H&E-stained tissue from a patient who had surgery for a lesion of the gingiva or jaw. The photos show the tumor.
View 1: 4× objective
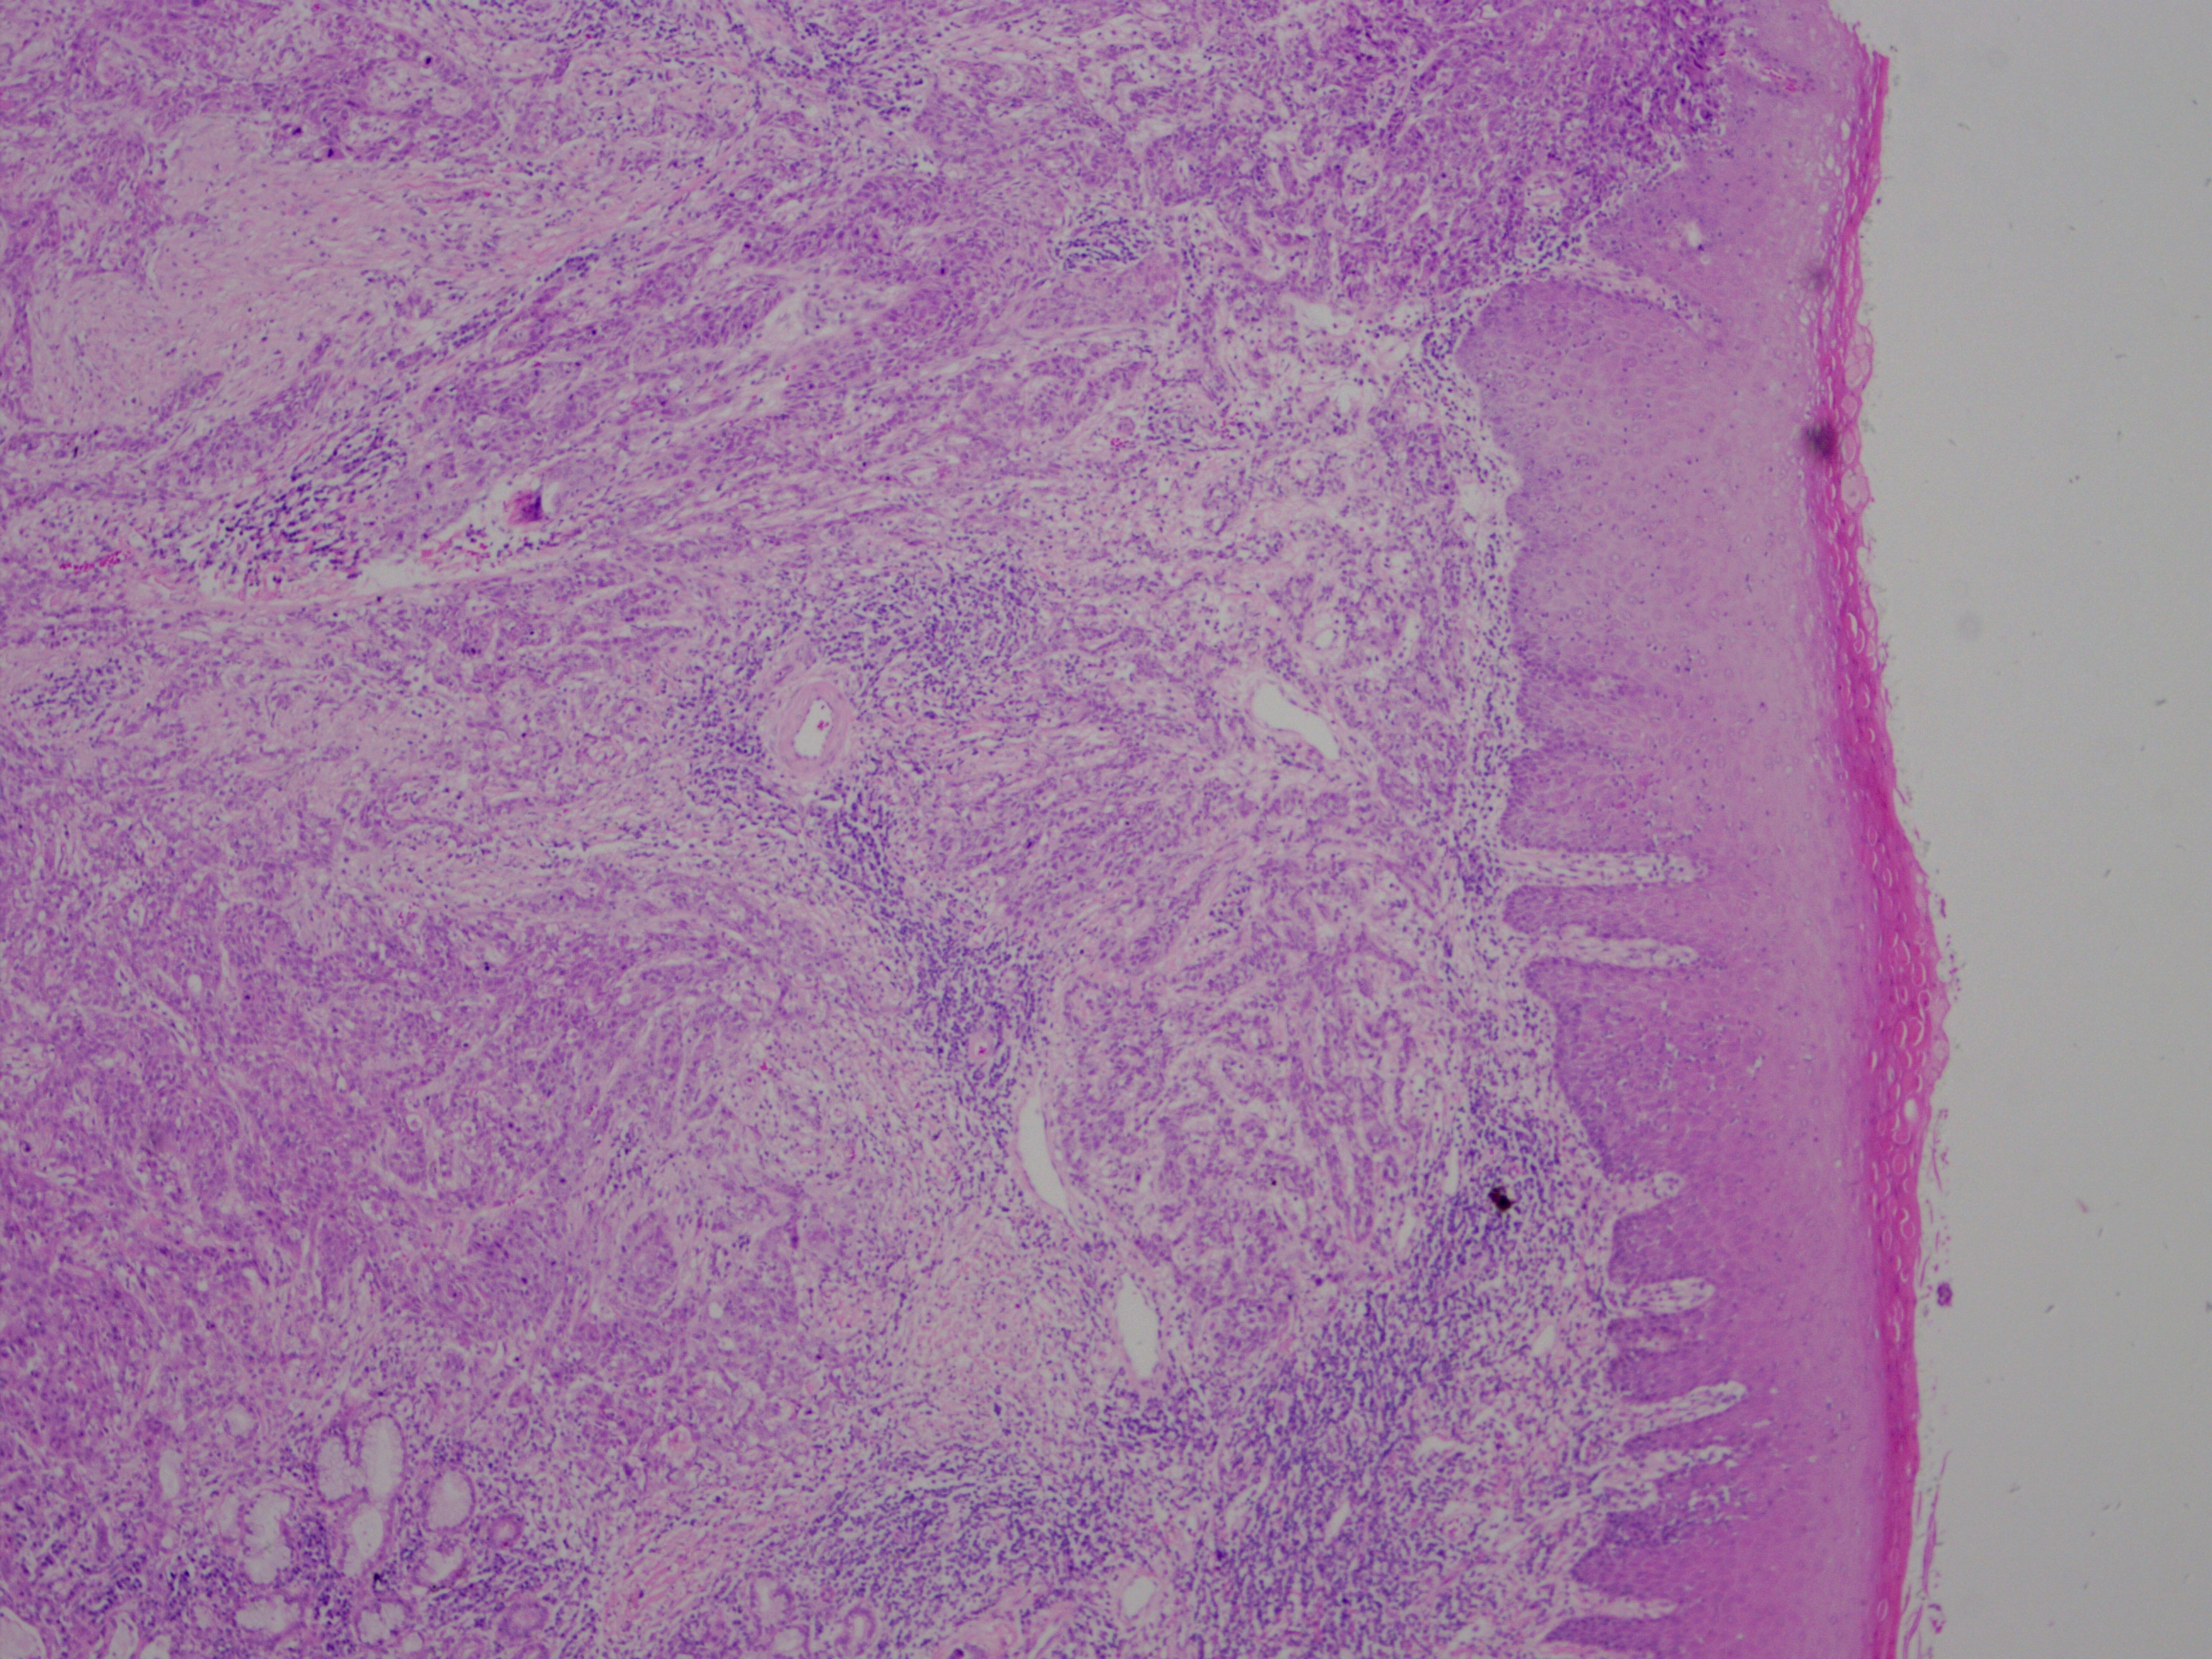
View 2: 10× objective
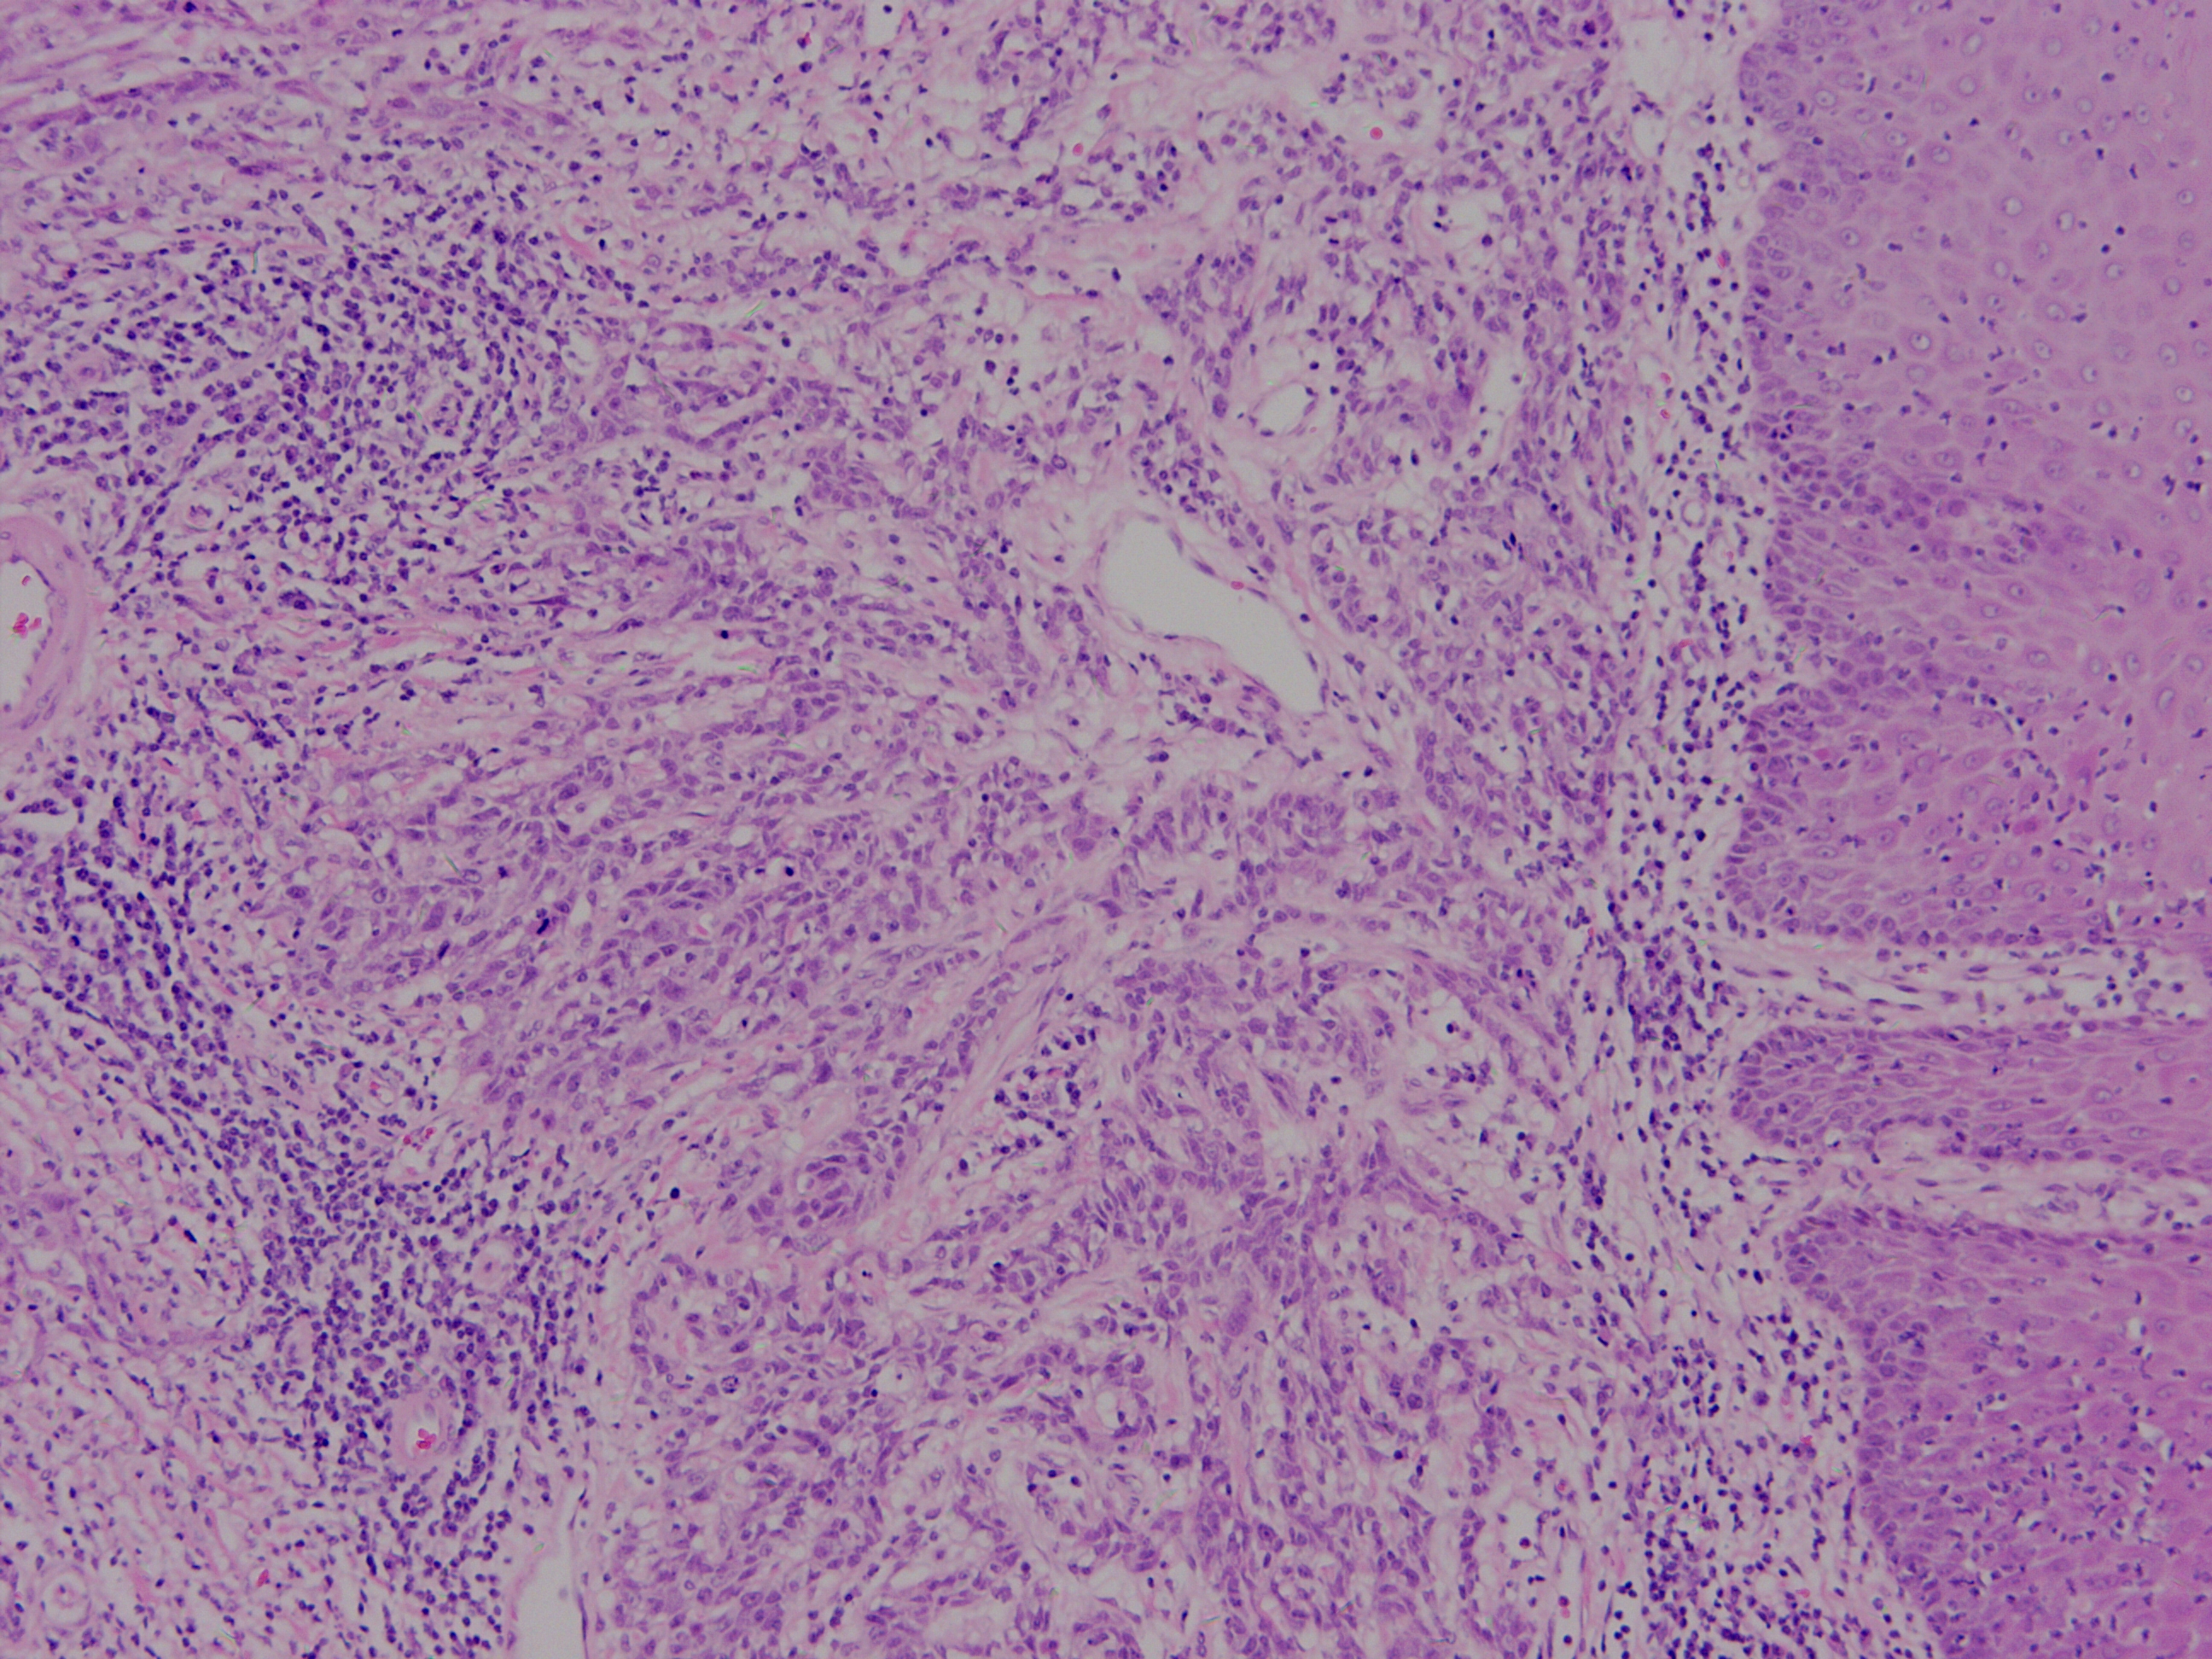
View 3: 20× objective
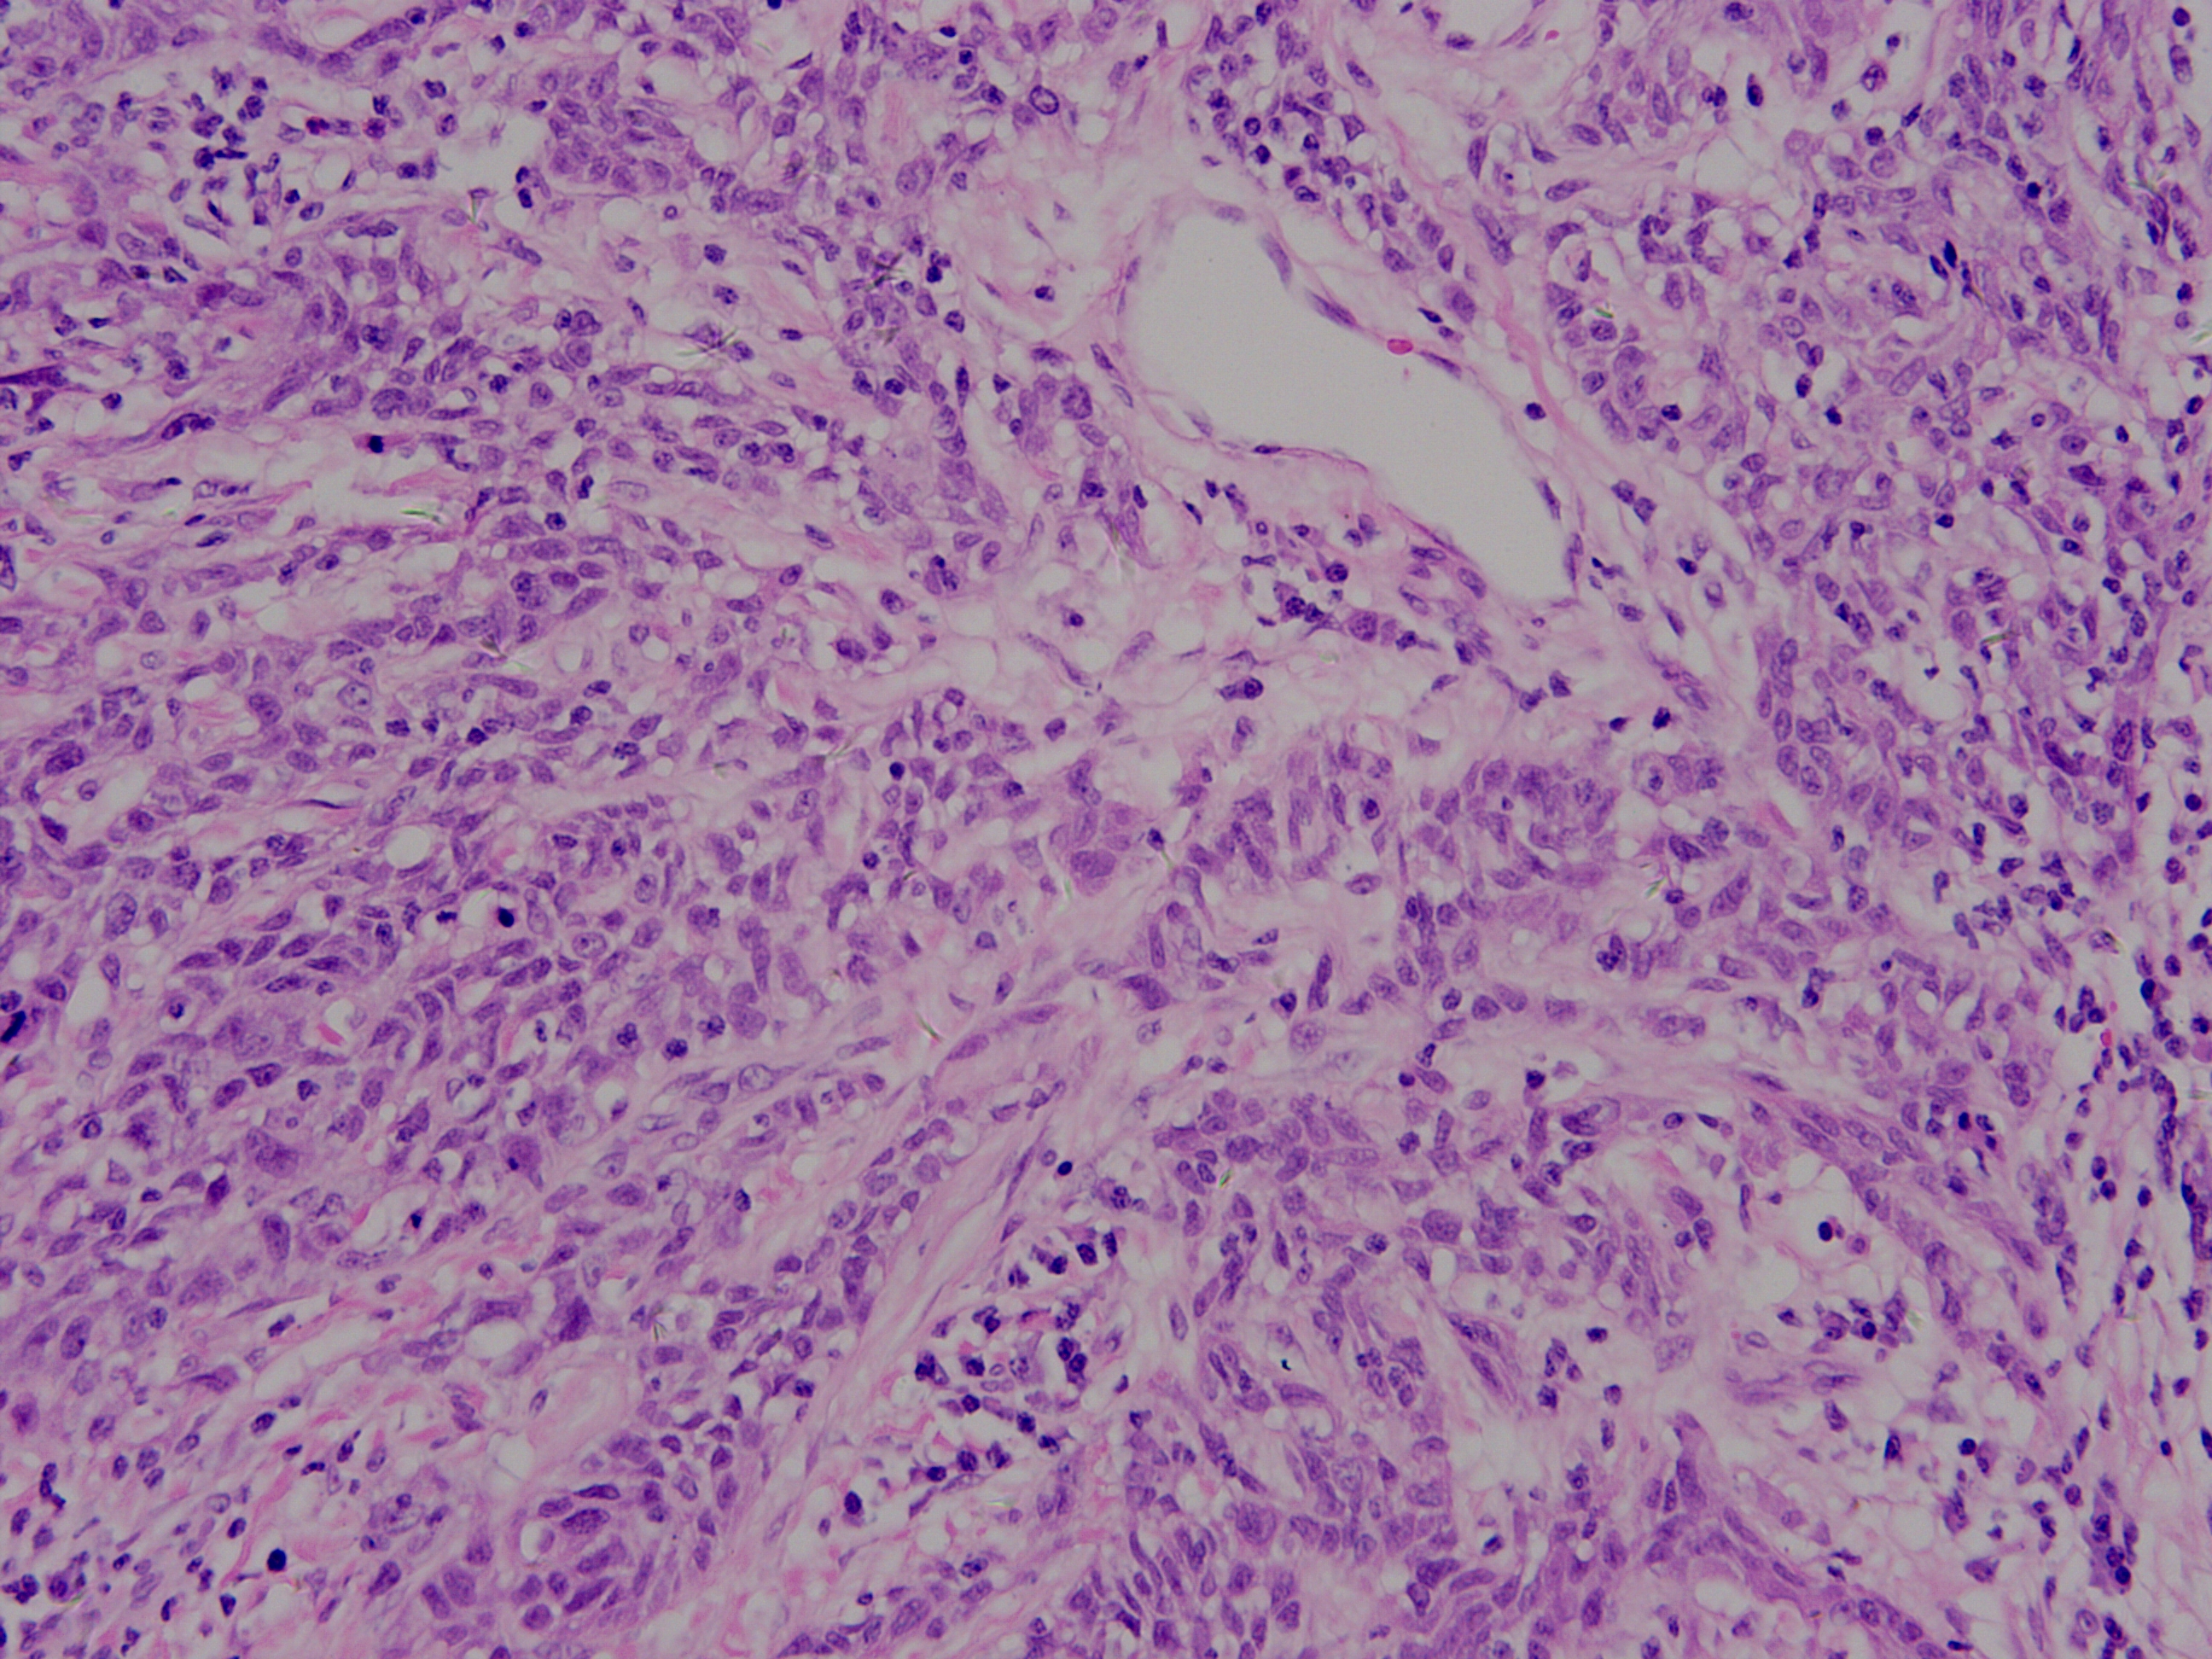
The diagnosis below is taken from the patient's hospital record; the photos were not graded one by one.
The patient's tumor was reported as oral squamous cell carcinoma, moderately differentiated.